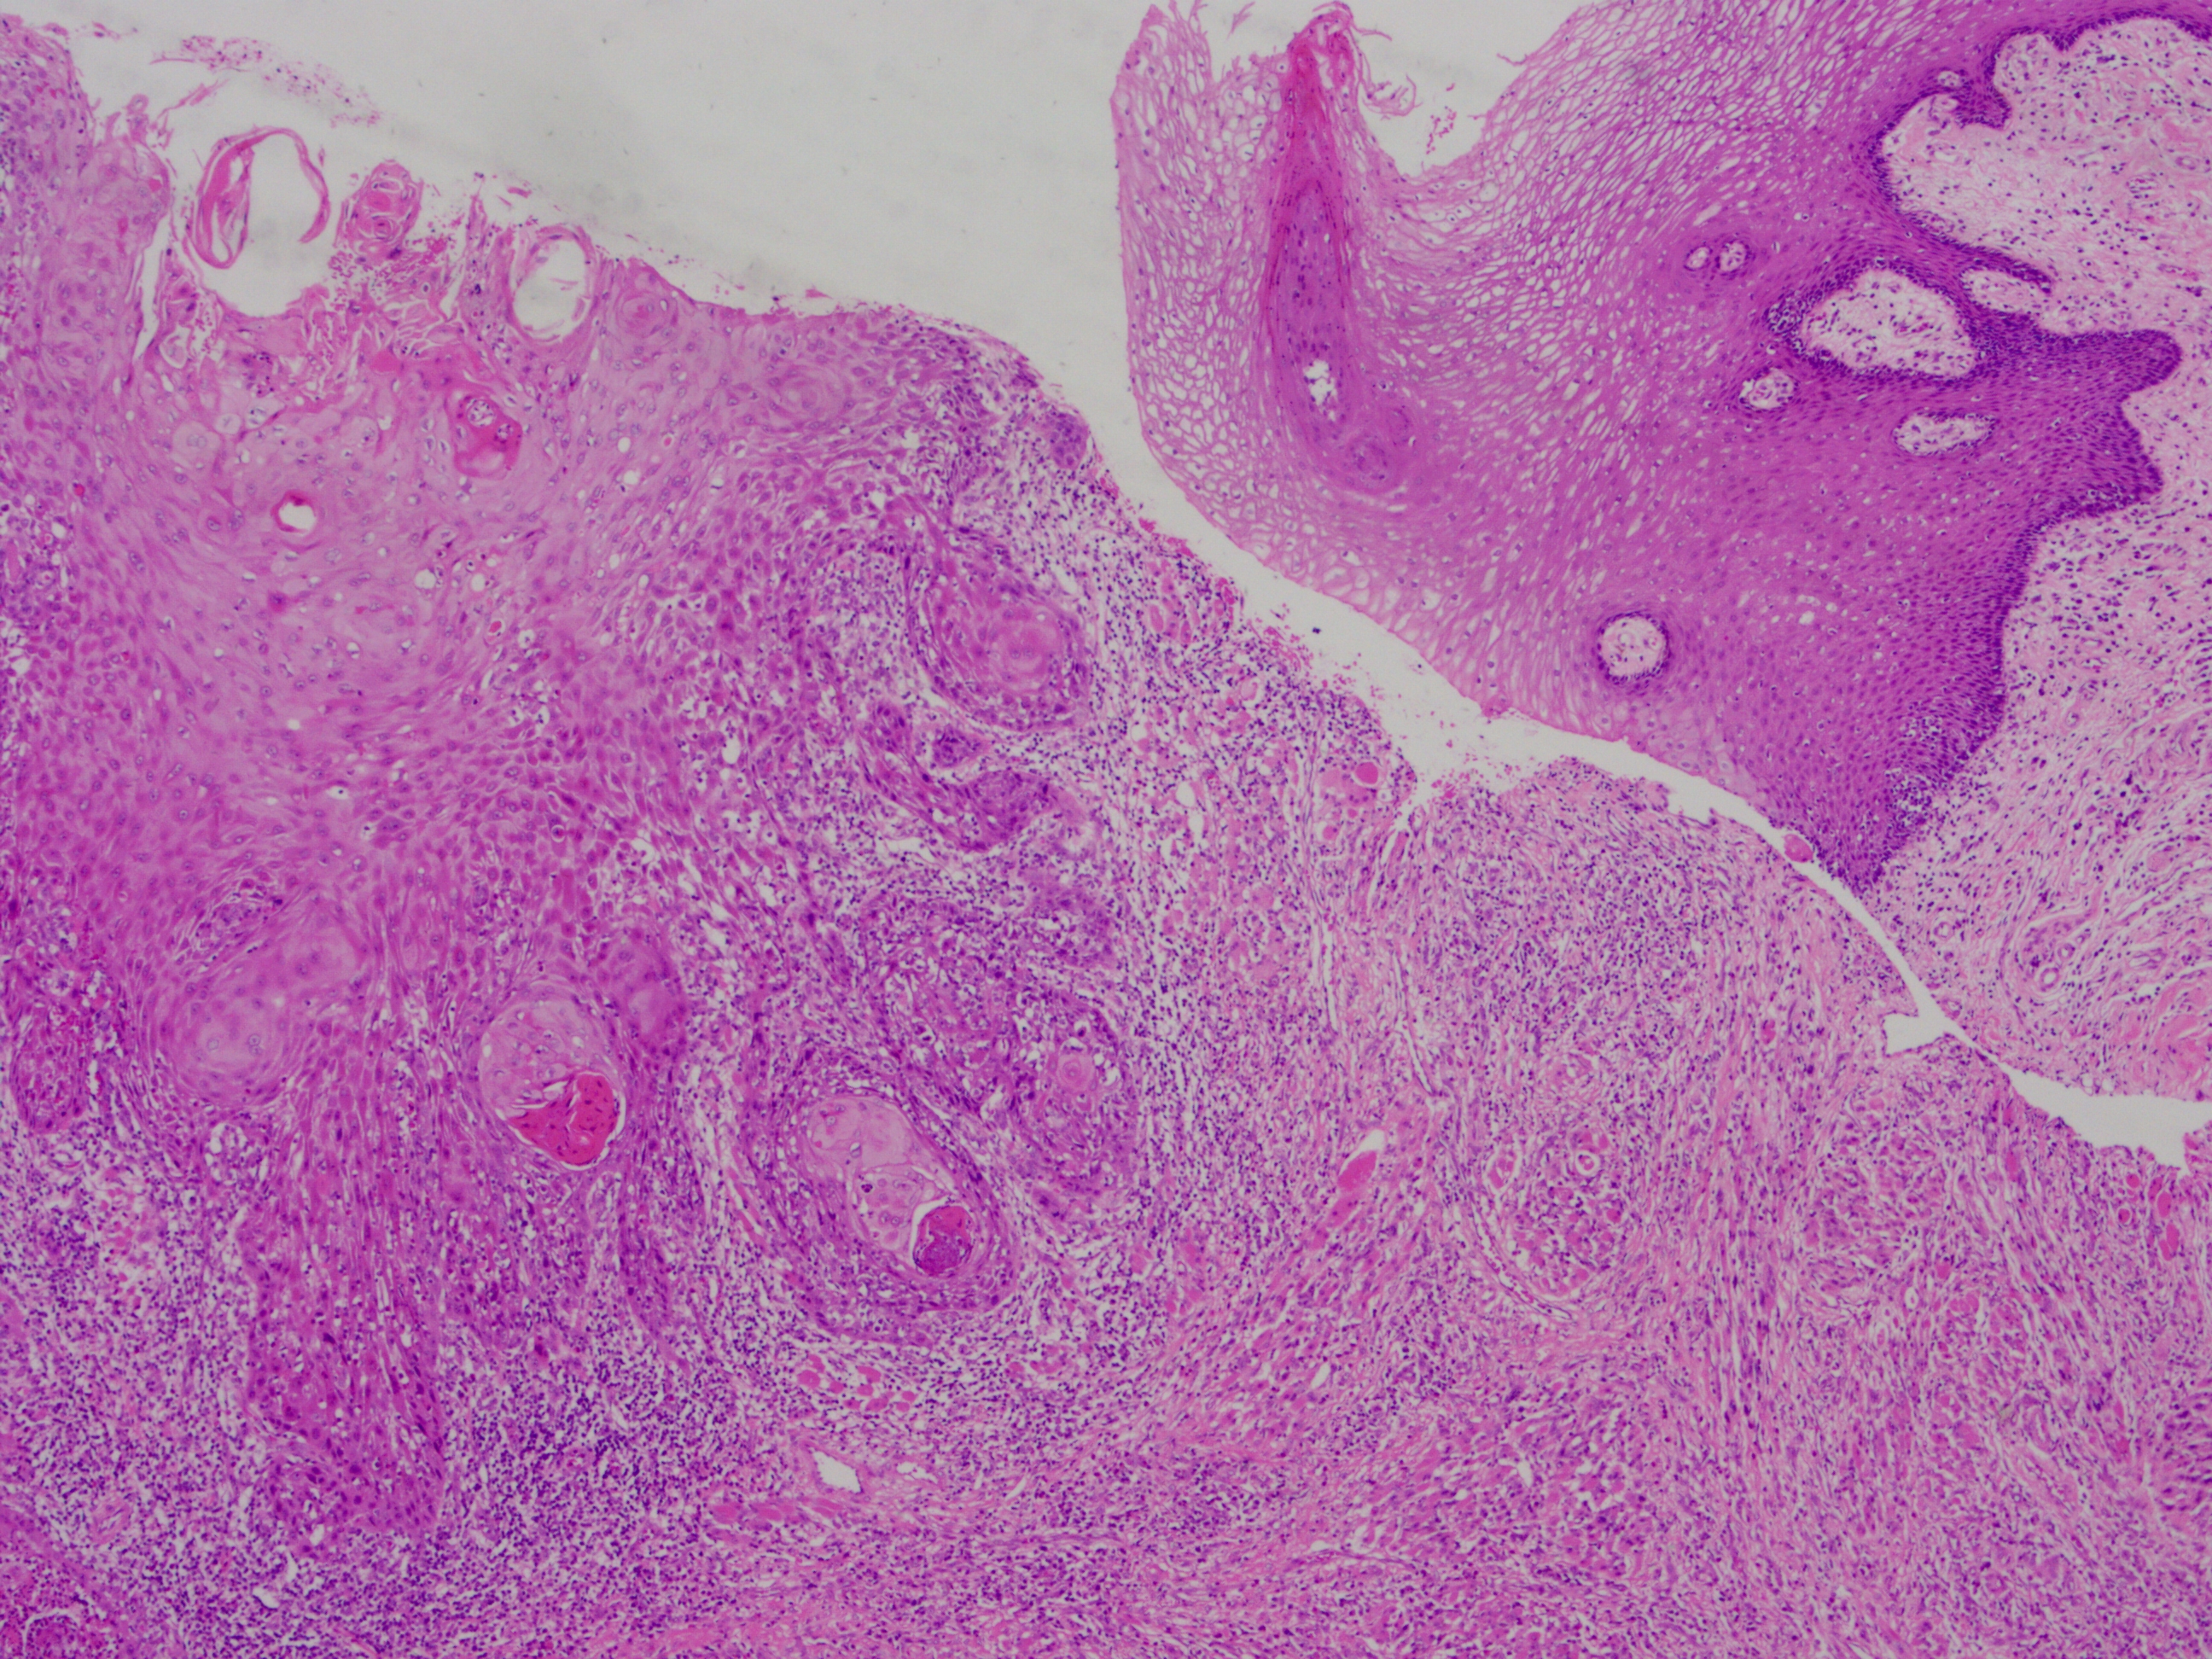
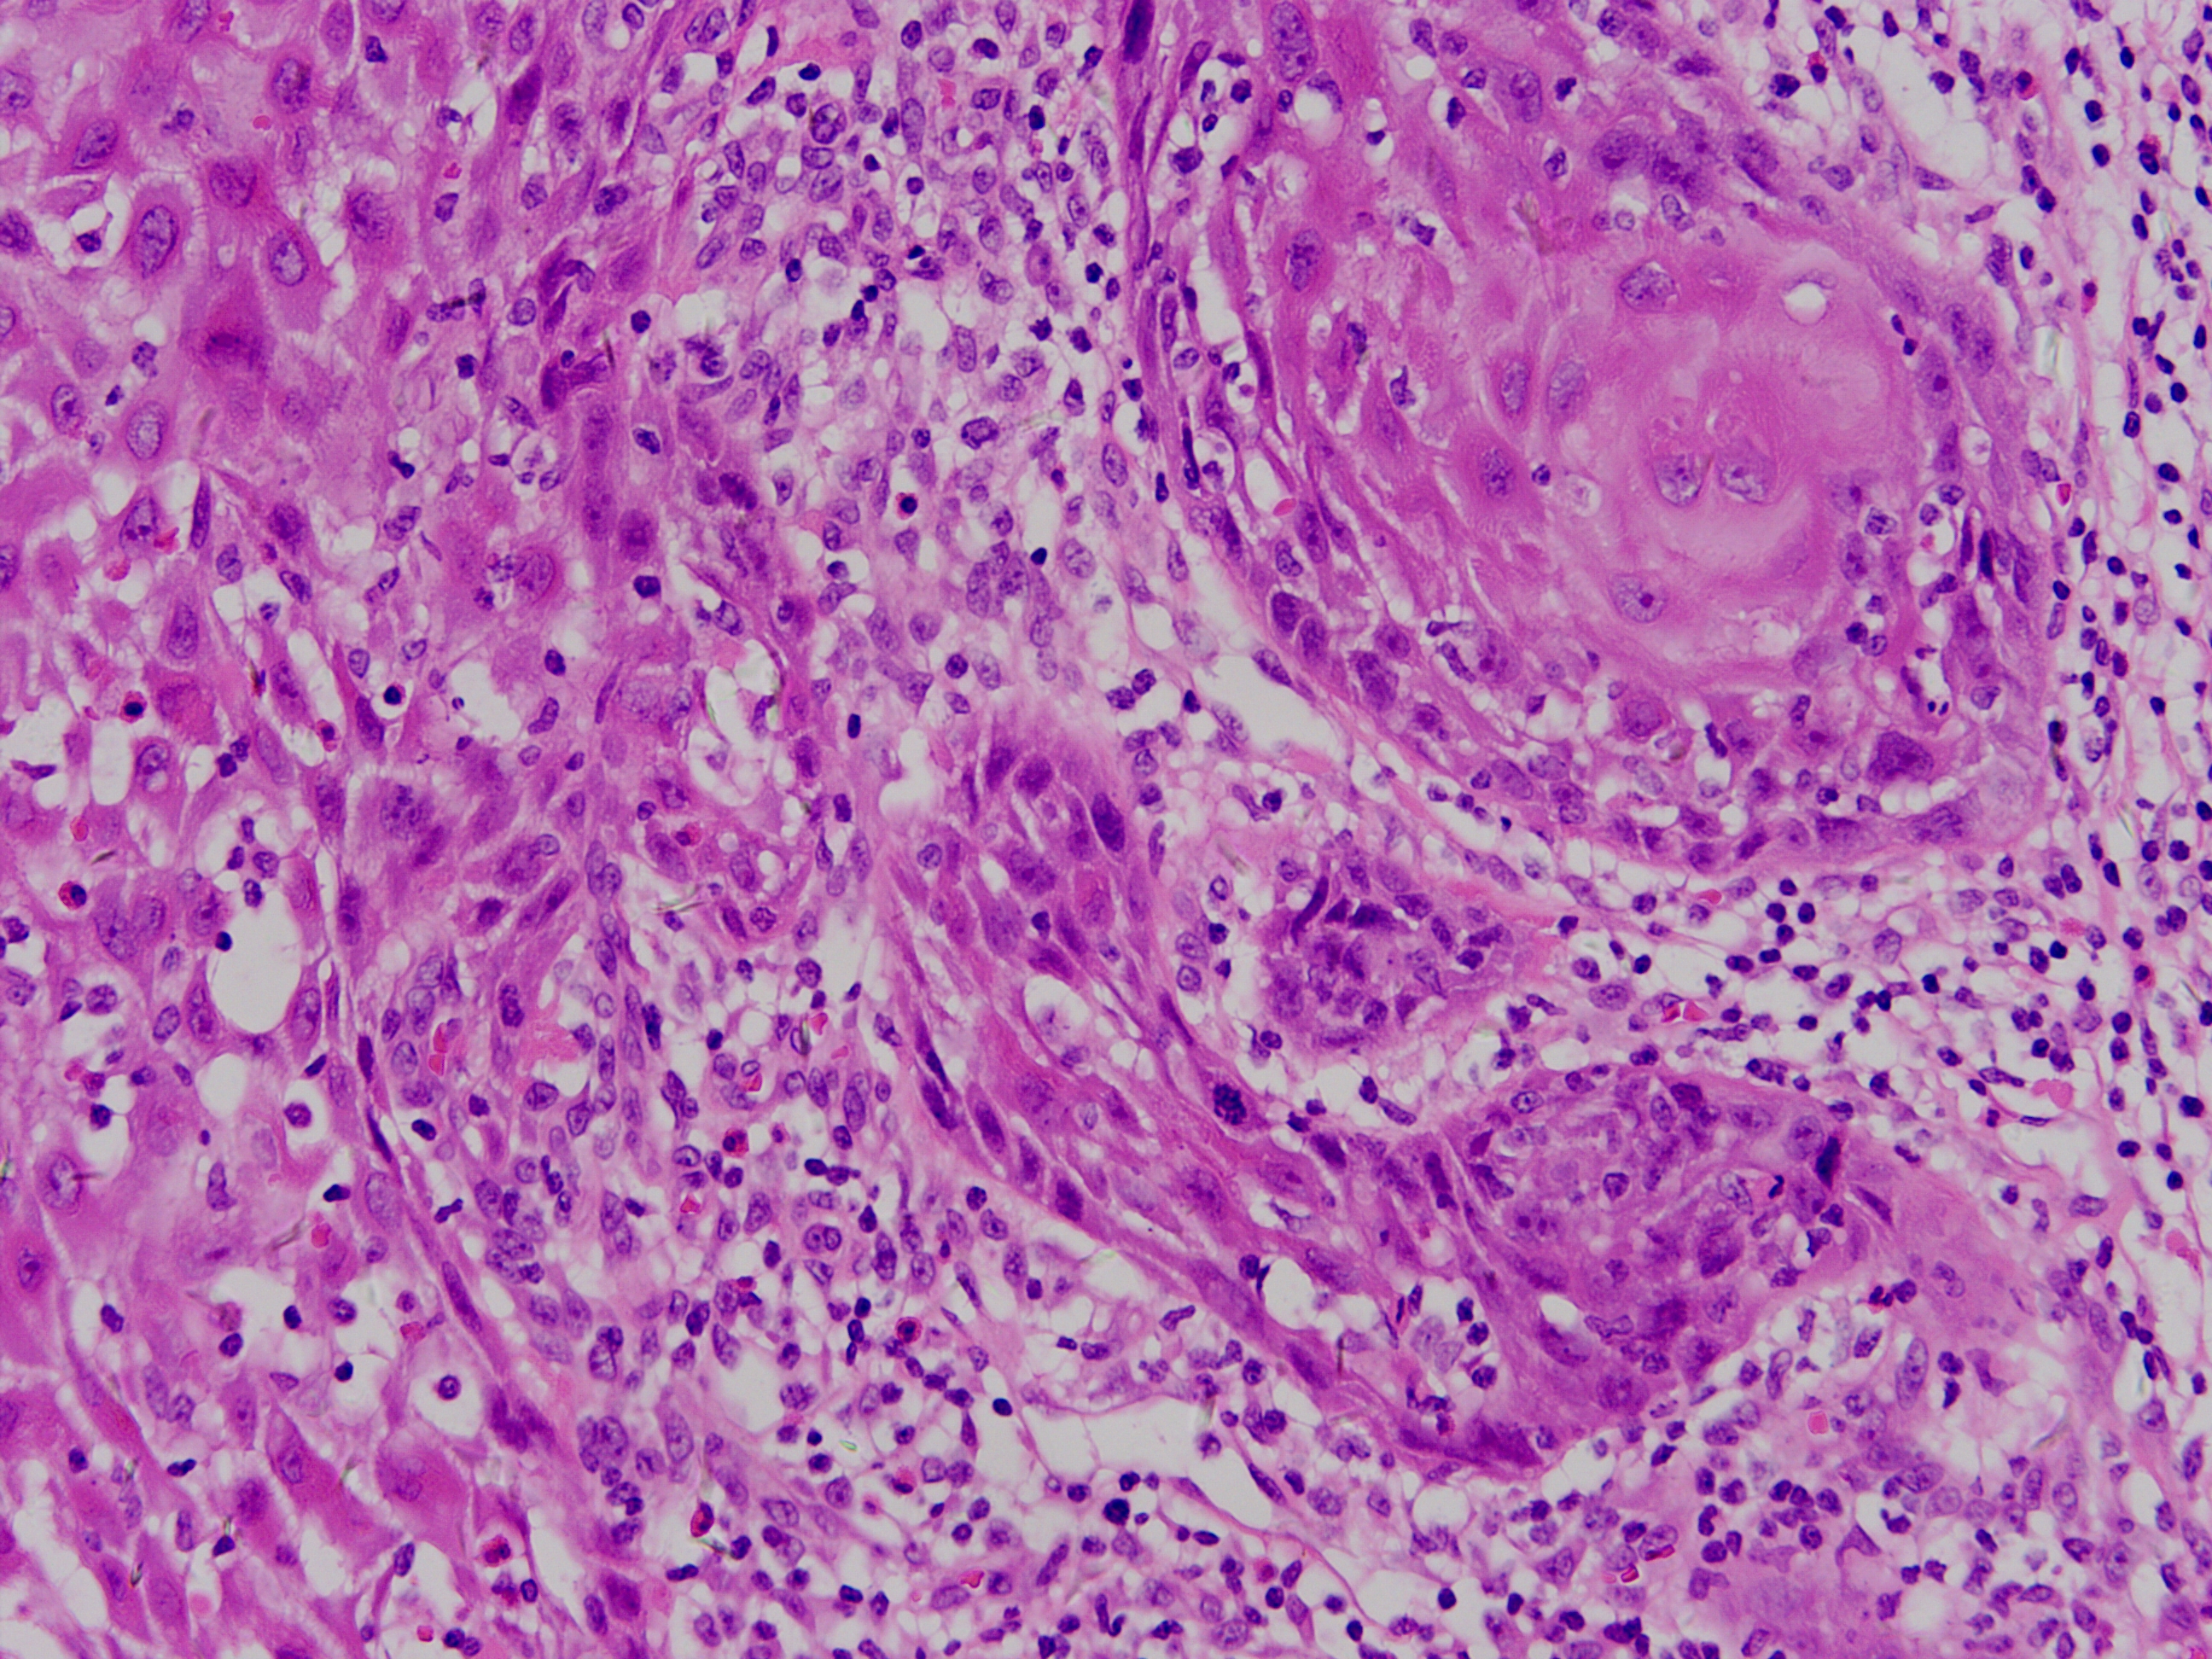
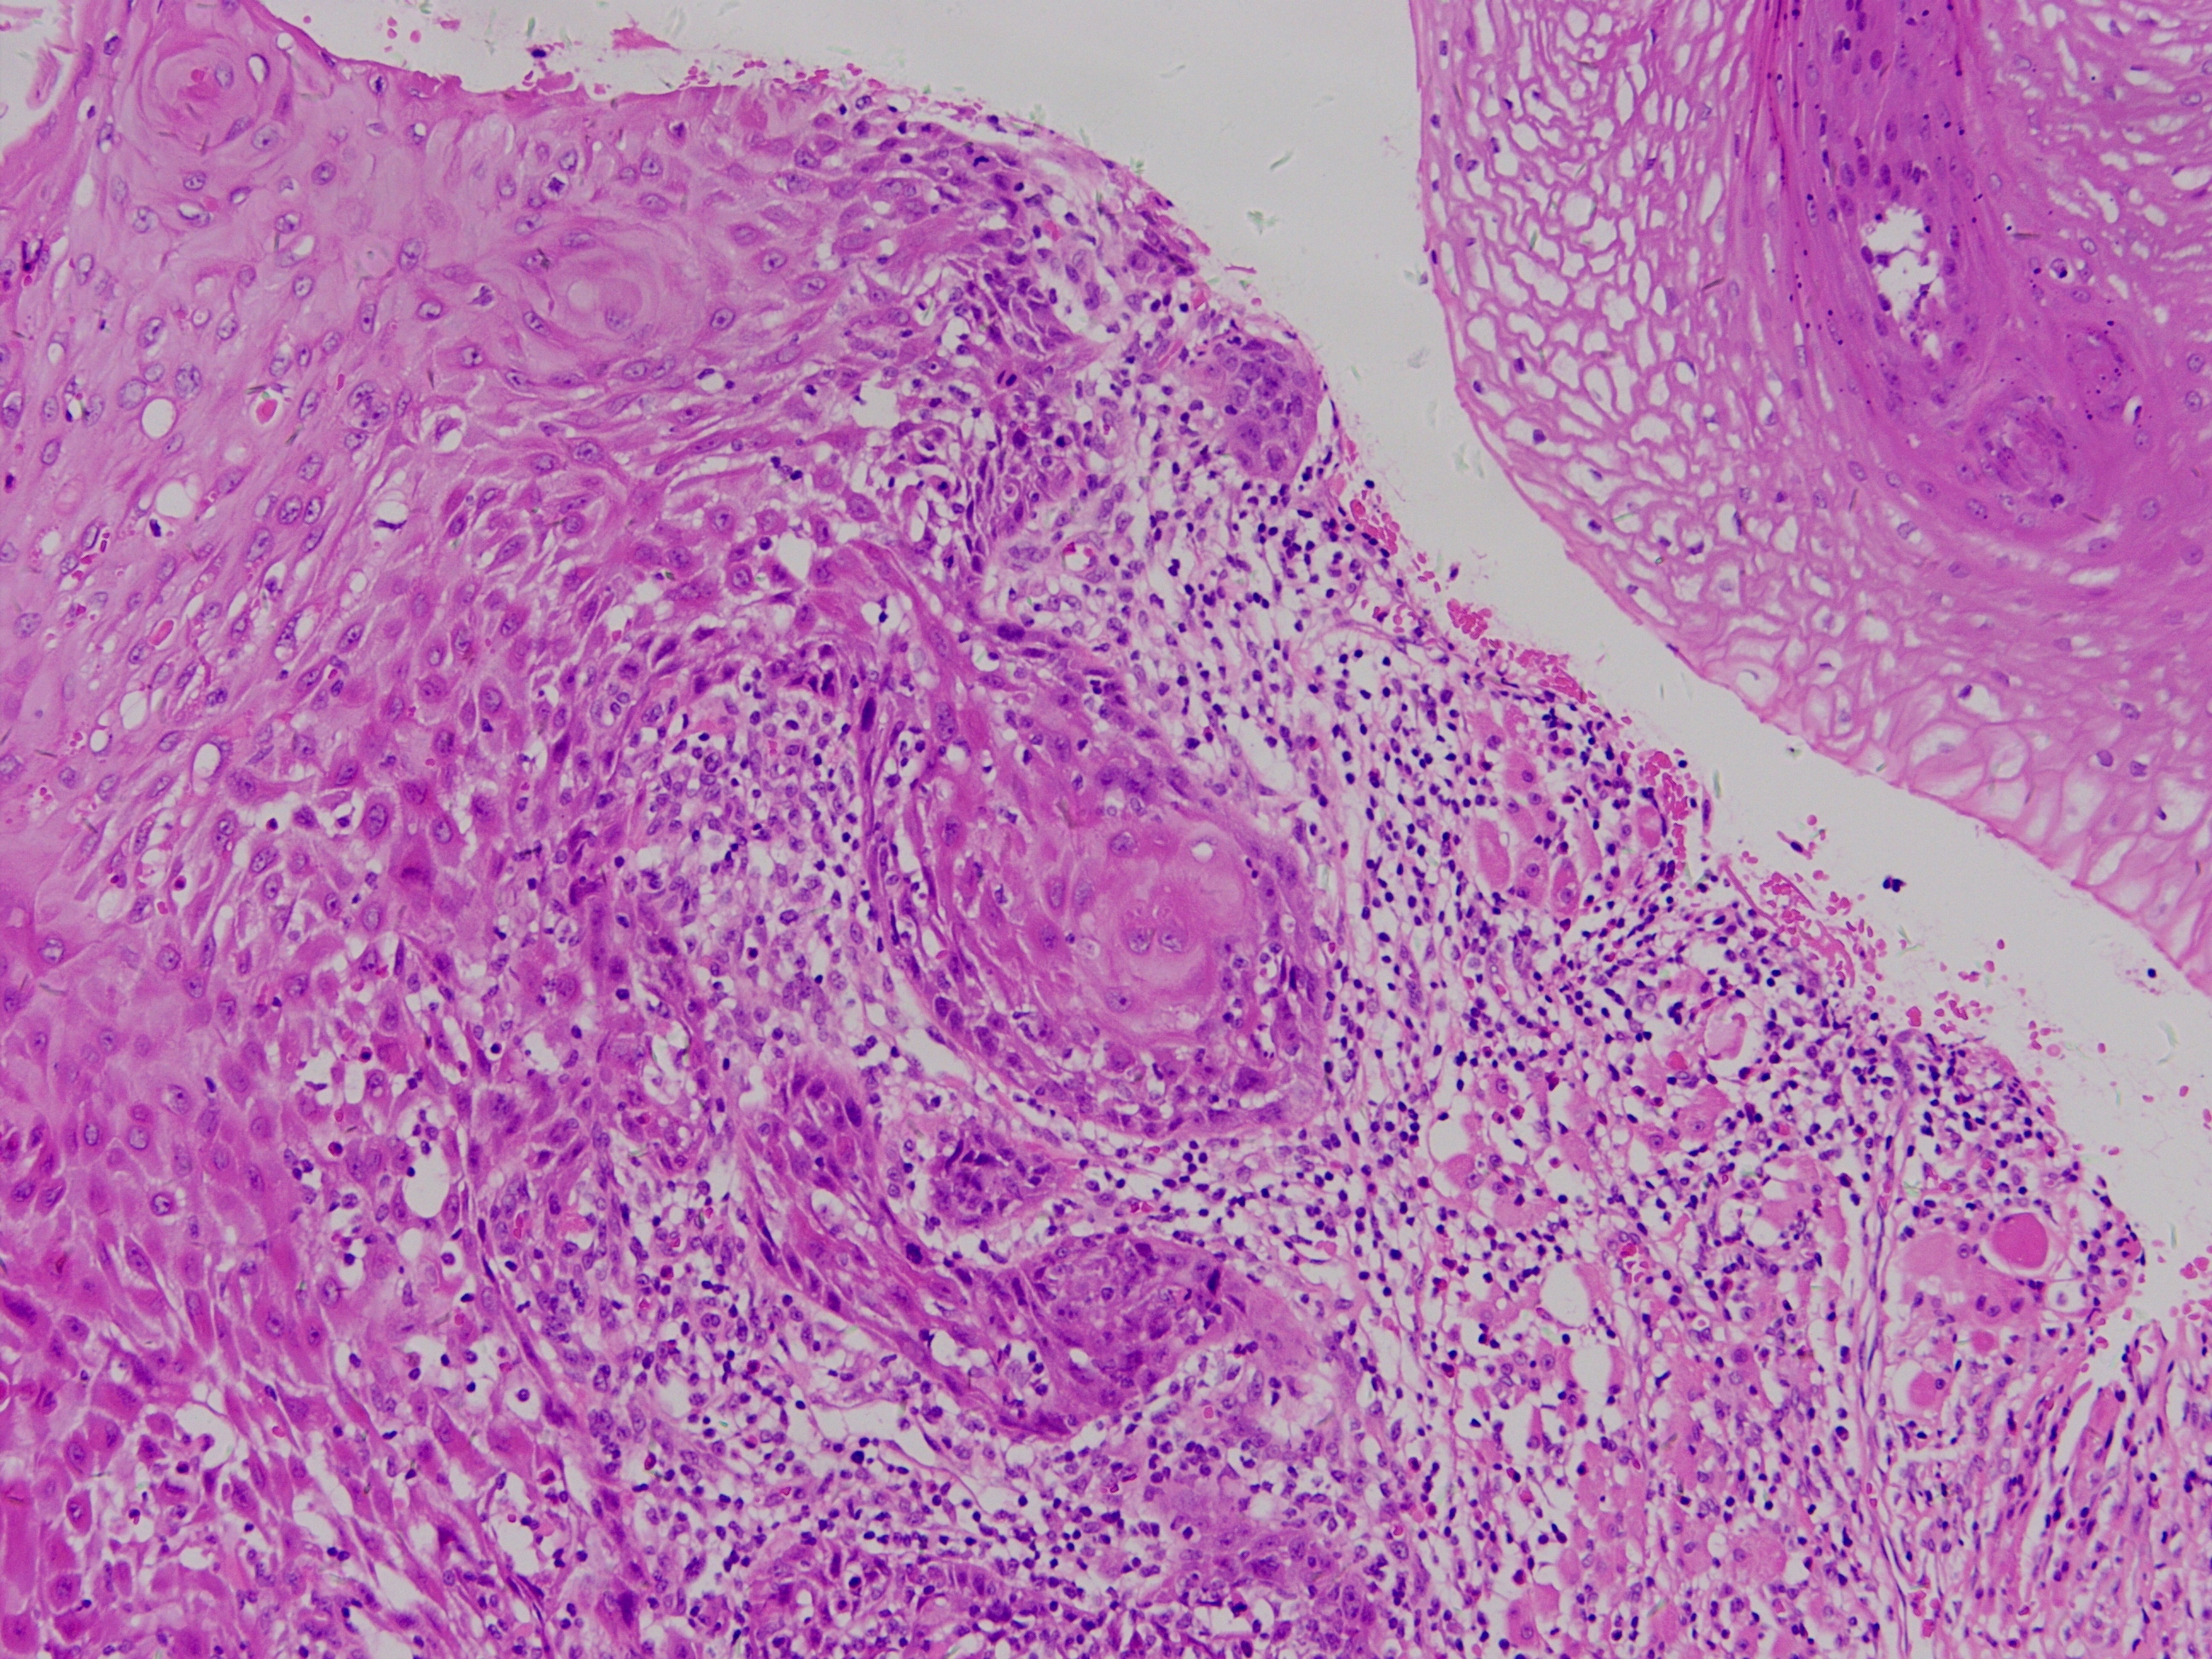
H&E section from the tongue showing the tumor using 4x, 20x and 10x objectives, in that order.
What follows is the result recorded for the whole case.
The tumor was diagnosed as moderately differentiated oral squamous cell carcinoma.